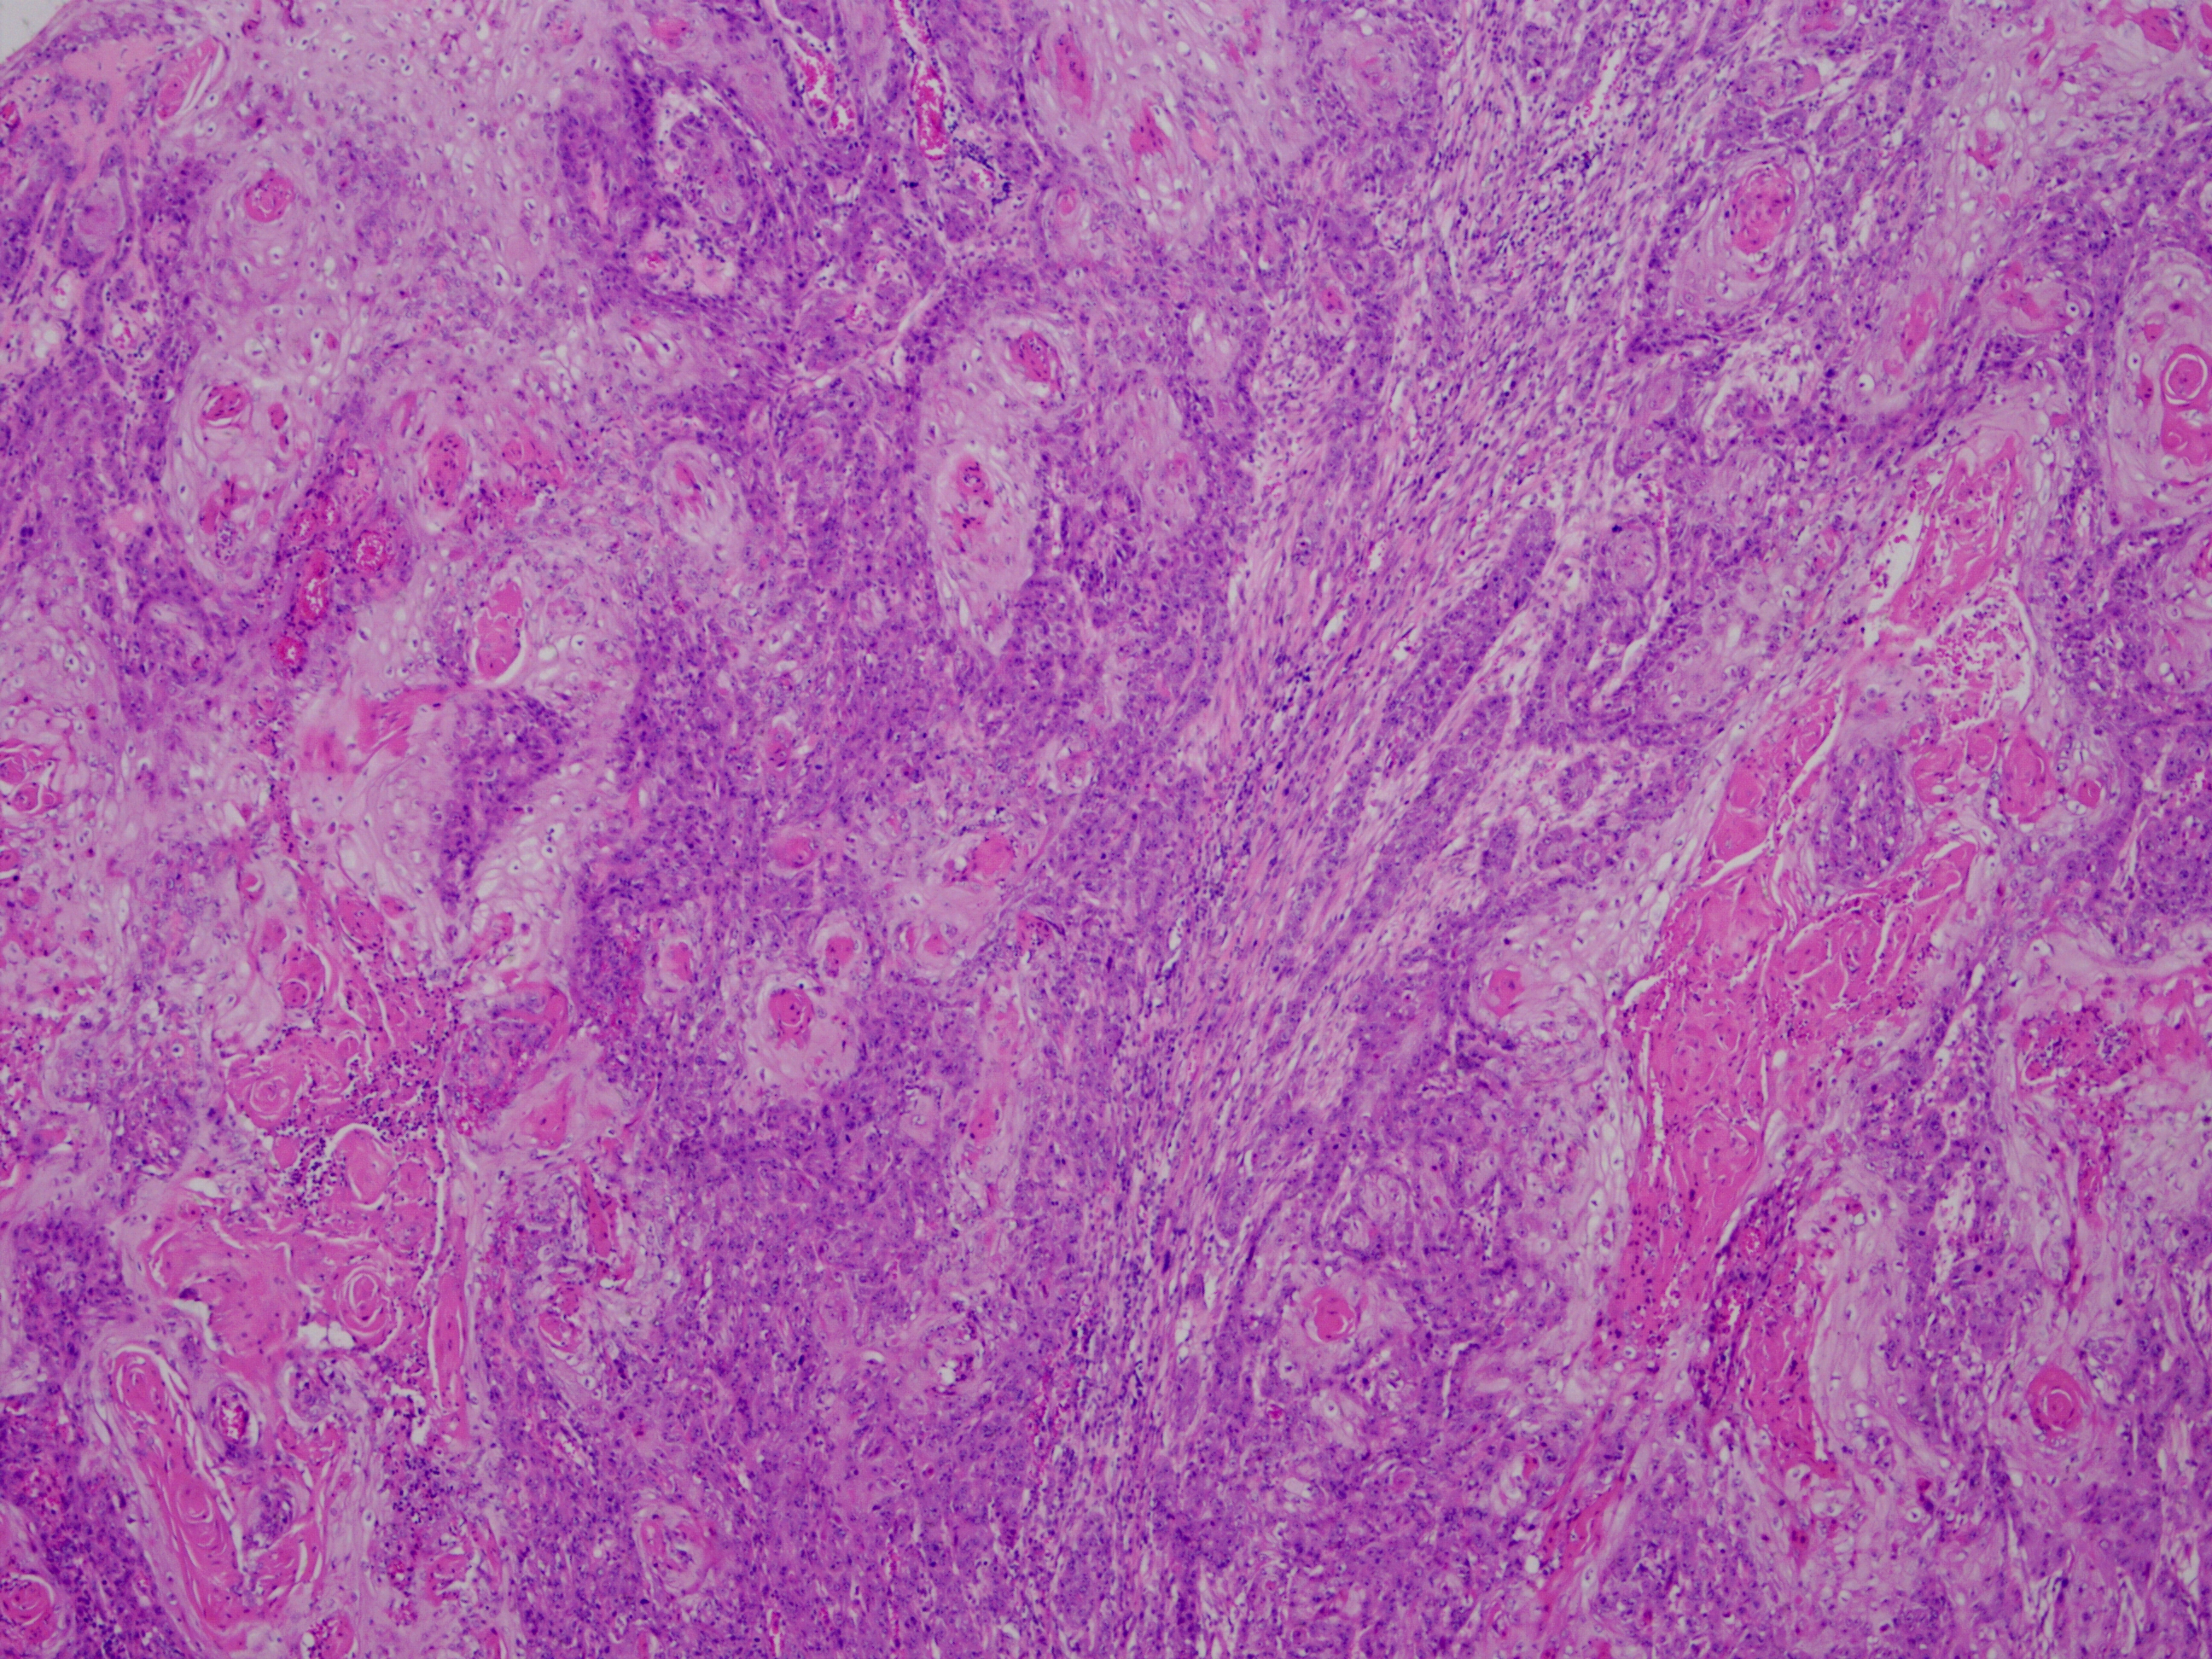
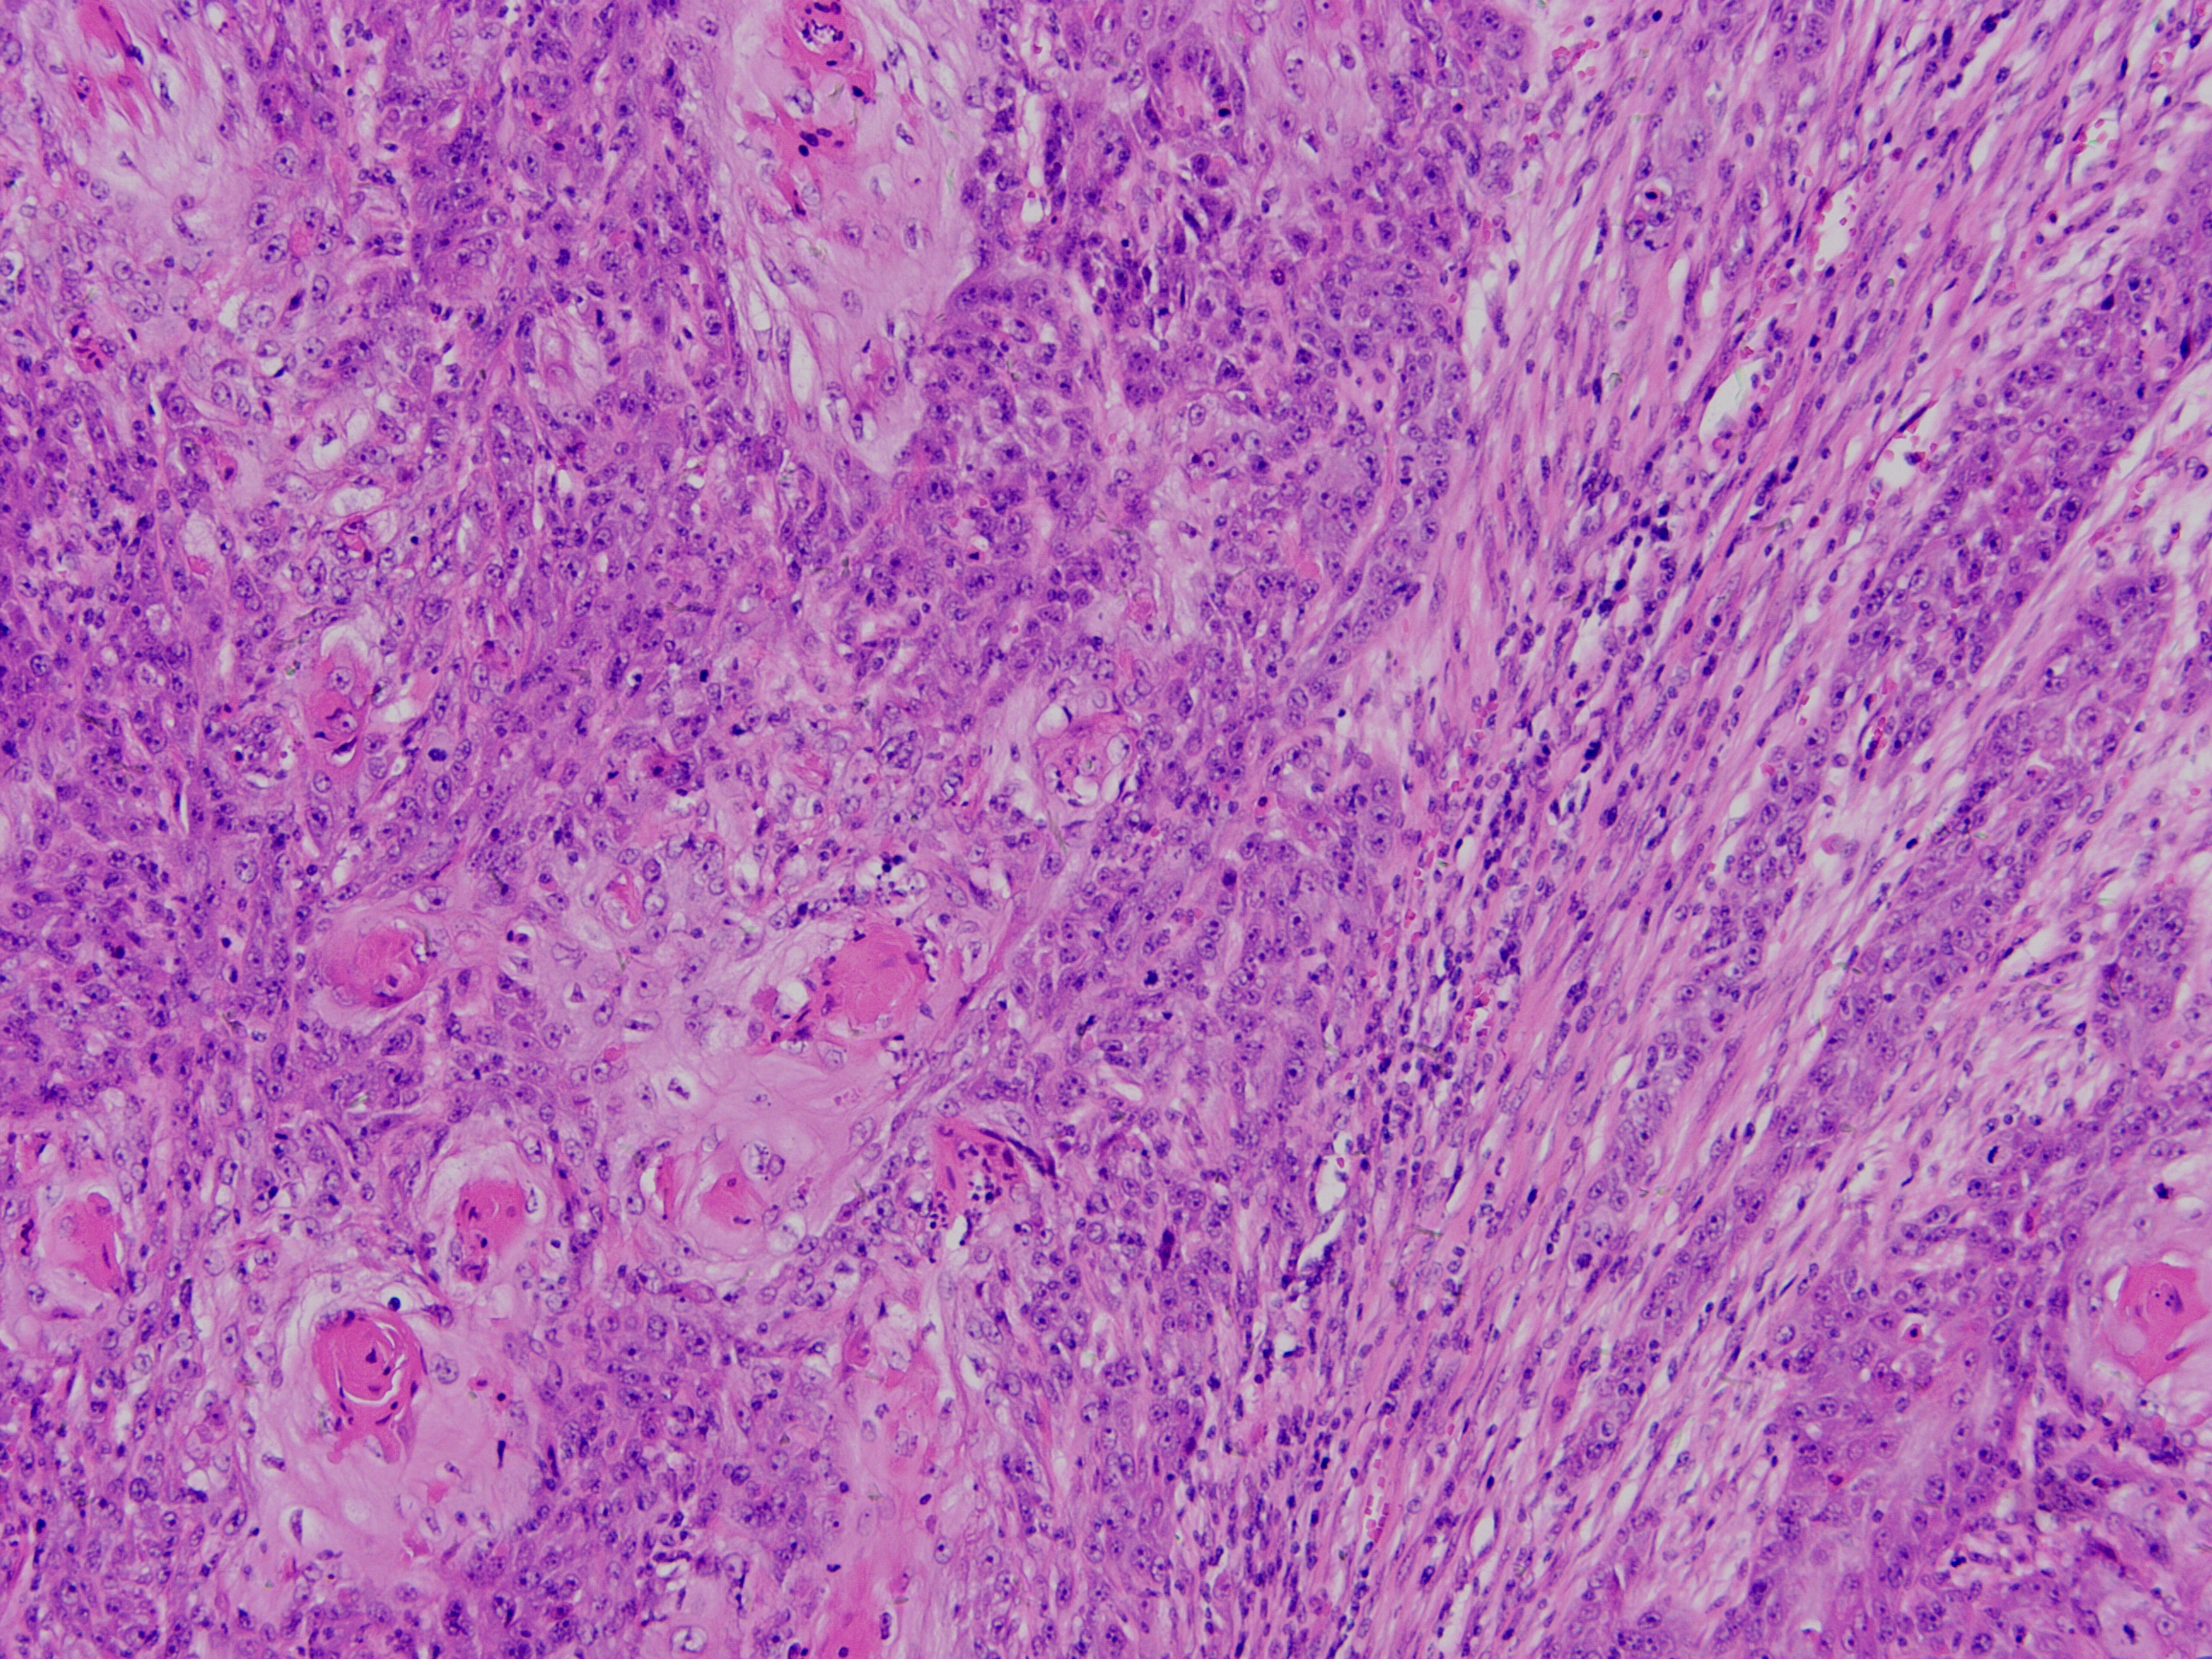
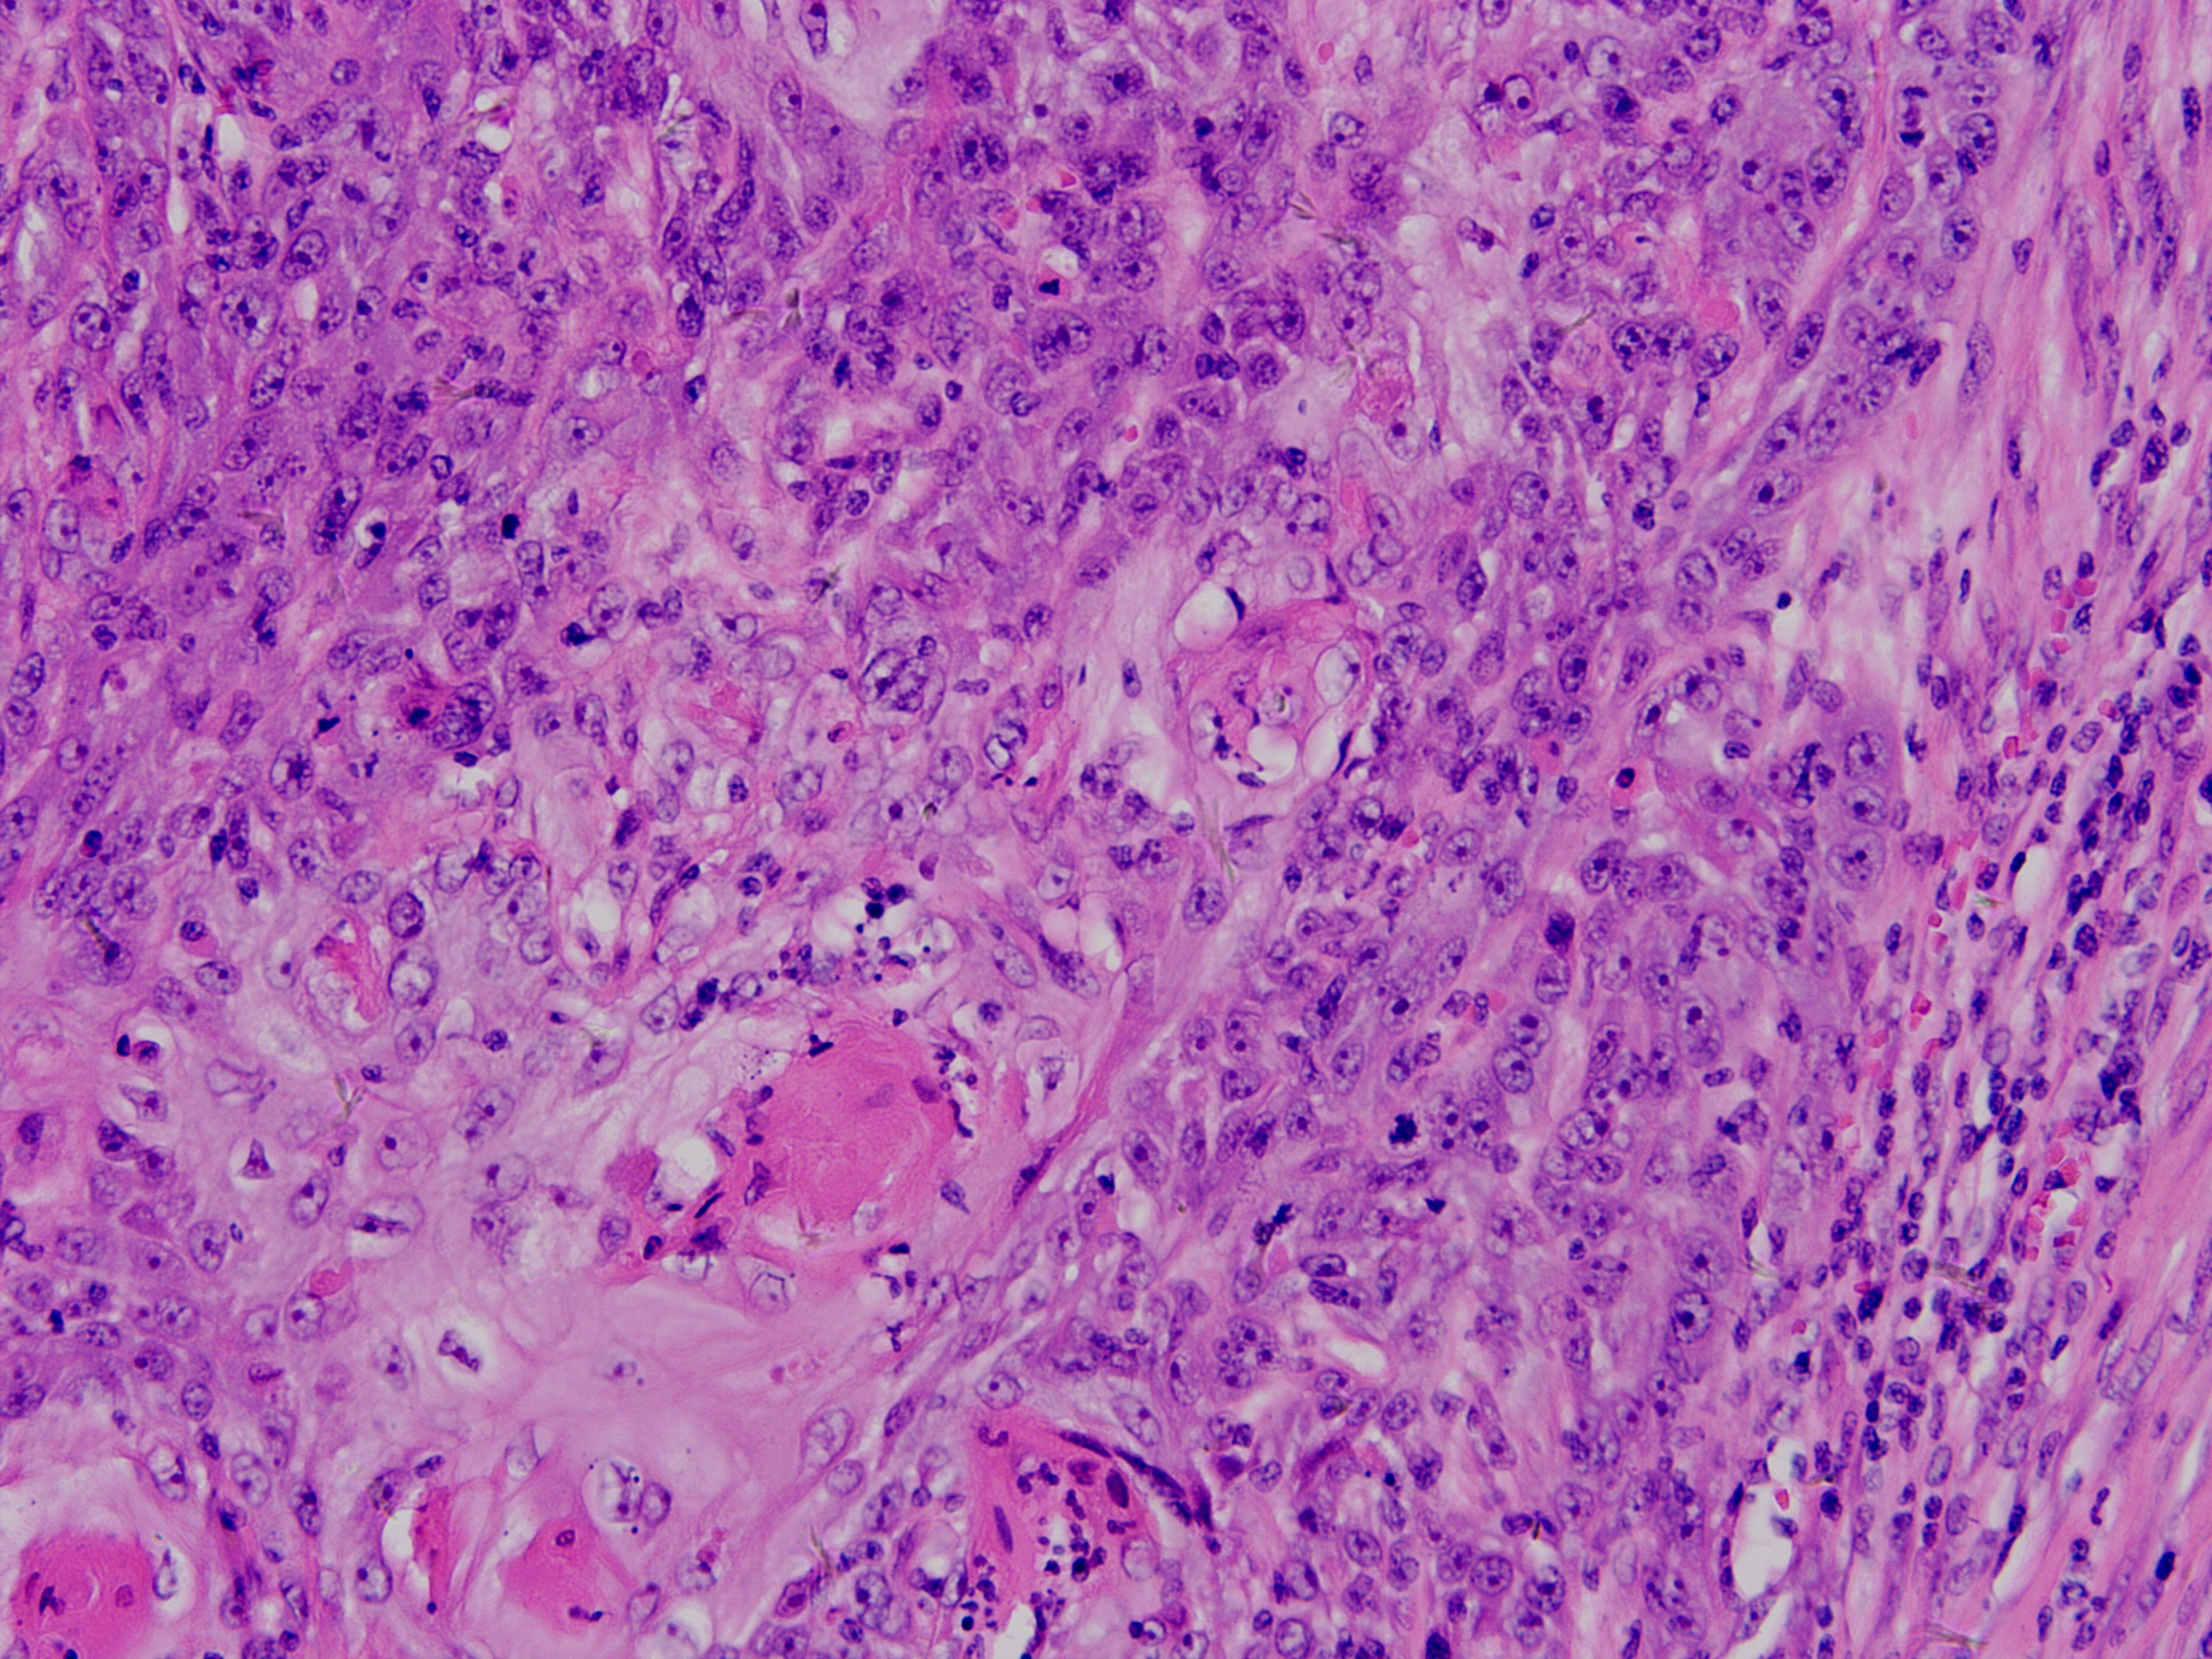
H&E section from the gingiva or jaw showing the center of the lesion with objectives of 4×, 10× and 20×, in that order.
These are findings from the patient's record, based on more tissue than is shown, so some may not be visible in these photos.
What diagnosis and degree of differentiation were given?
Oral squamous cell carcinoma, moderately differentiated.
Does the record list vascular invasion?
No.
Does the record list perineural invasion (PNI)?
Yes, this was recorded.
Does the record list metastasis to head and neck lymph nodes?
No.
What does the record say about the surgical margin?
Negative.